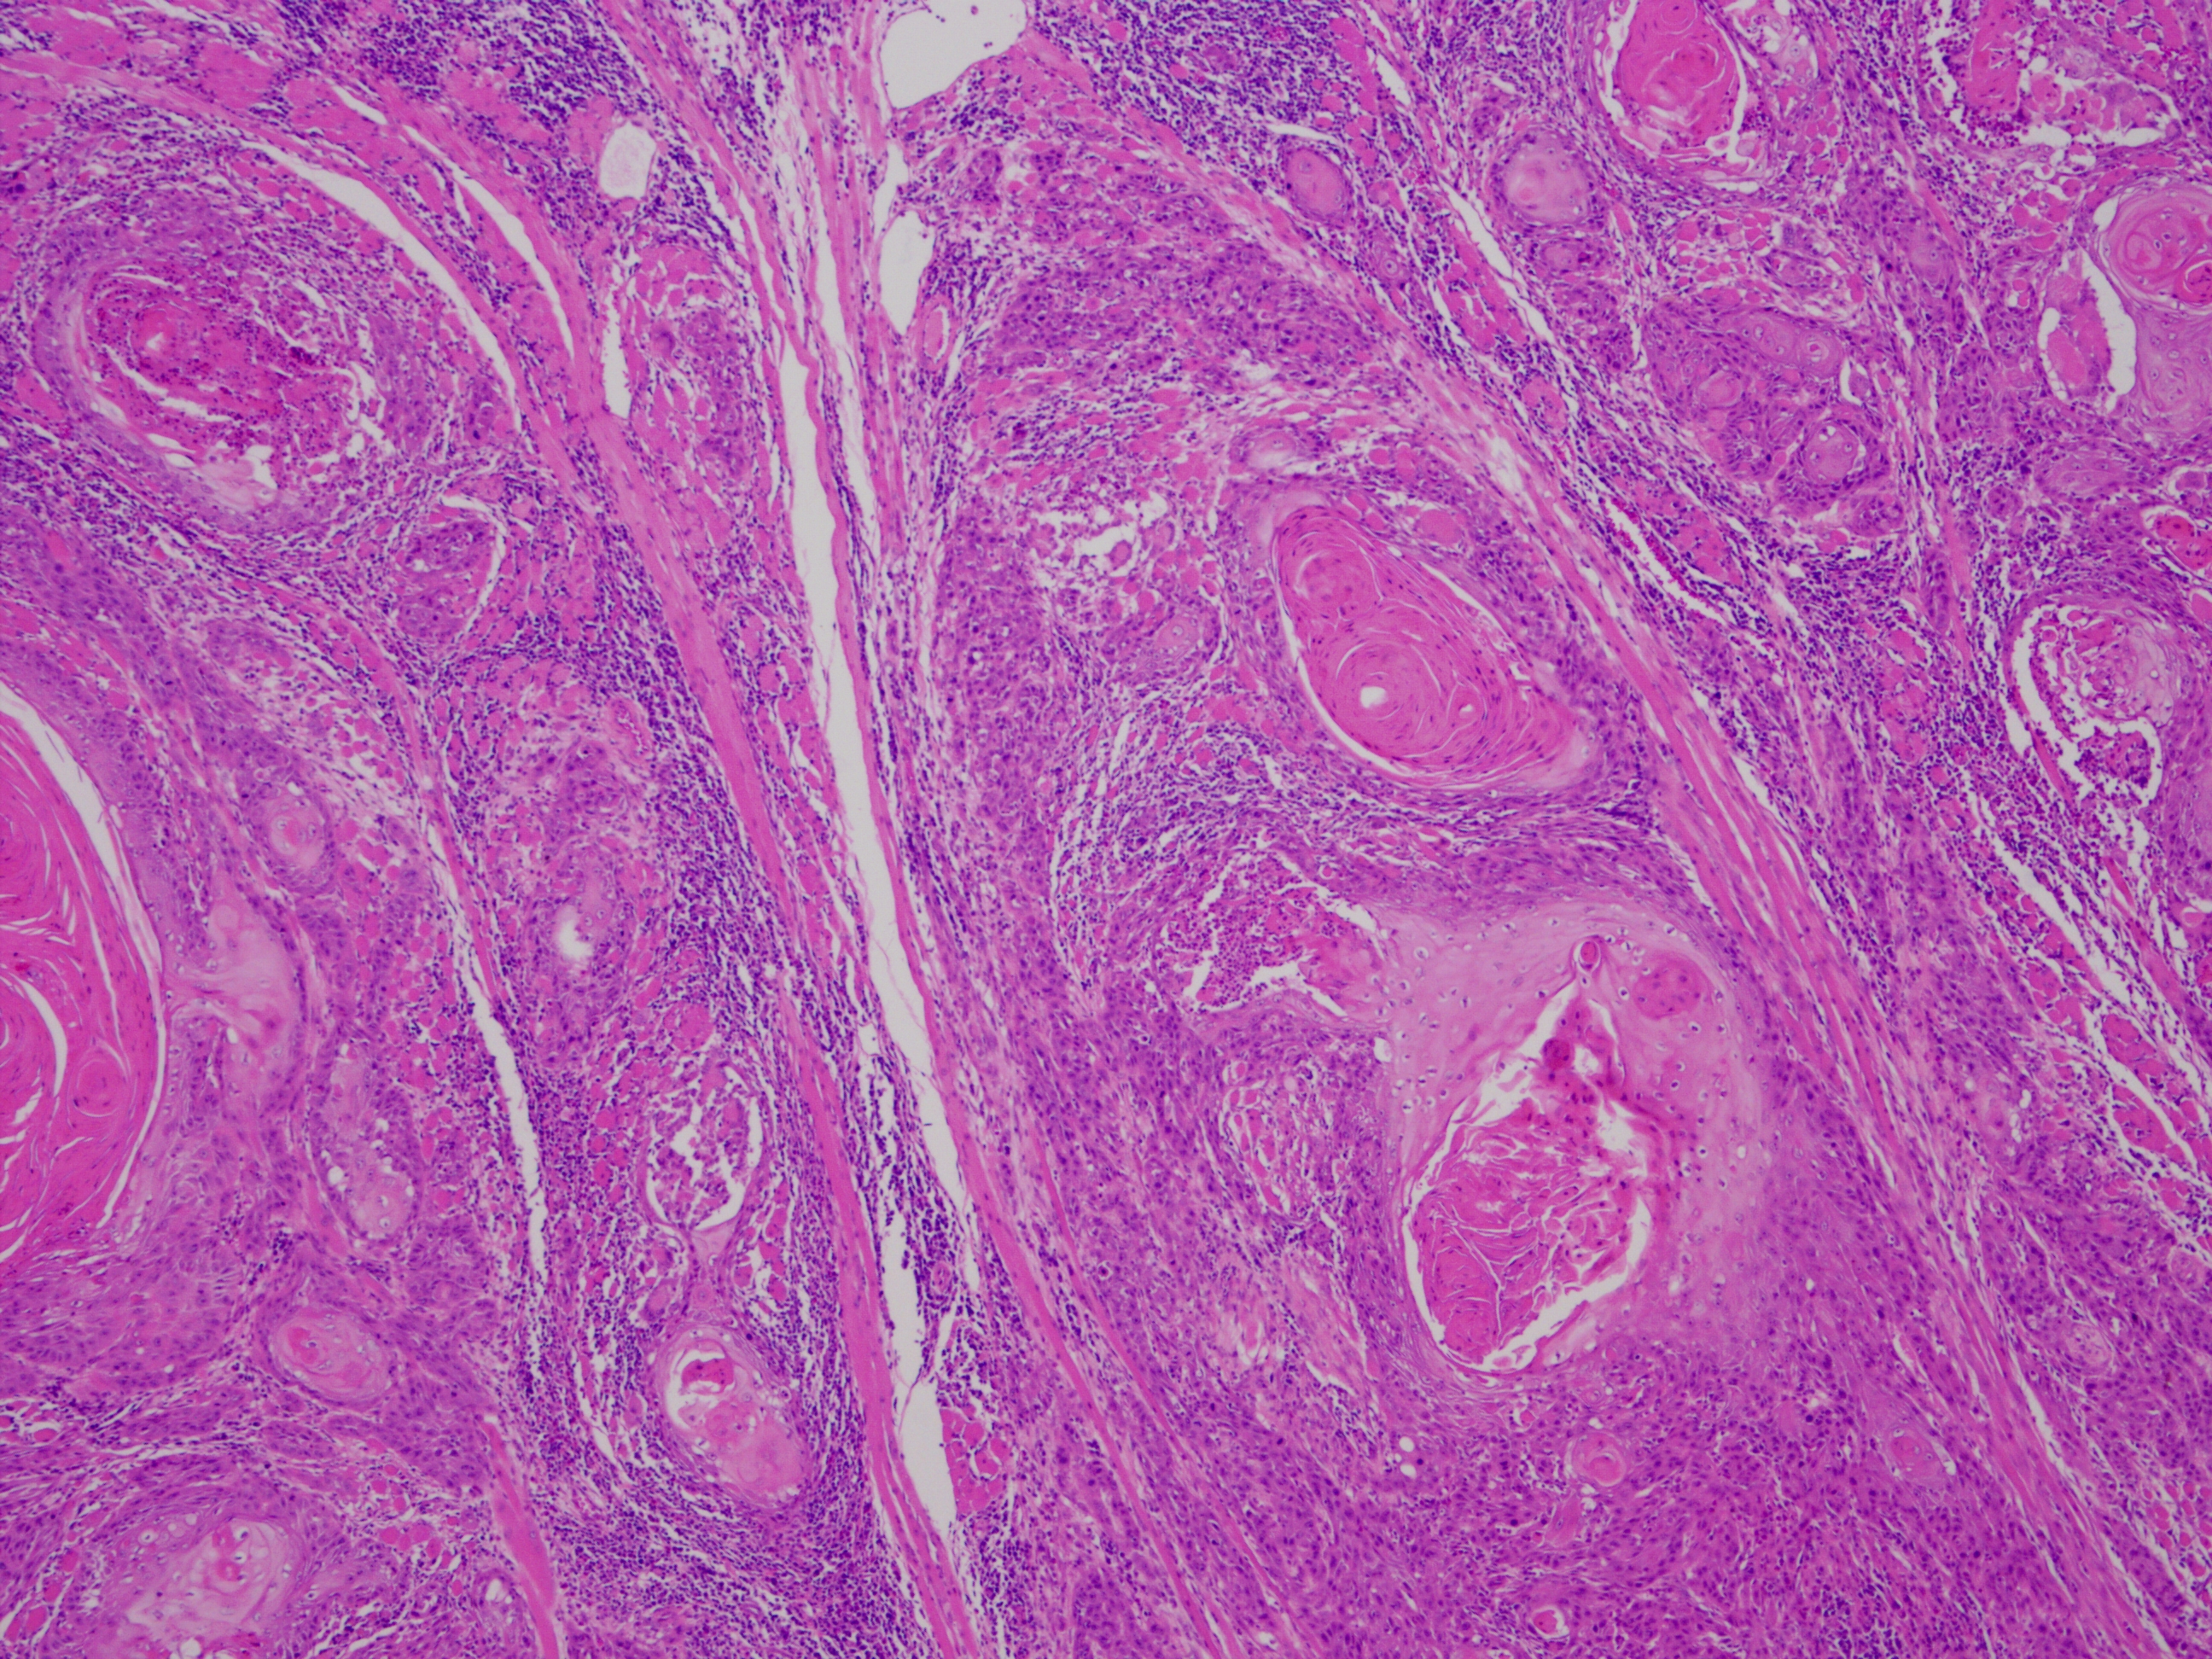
Above: original magnification ×40.
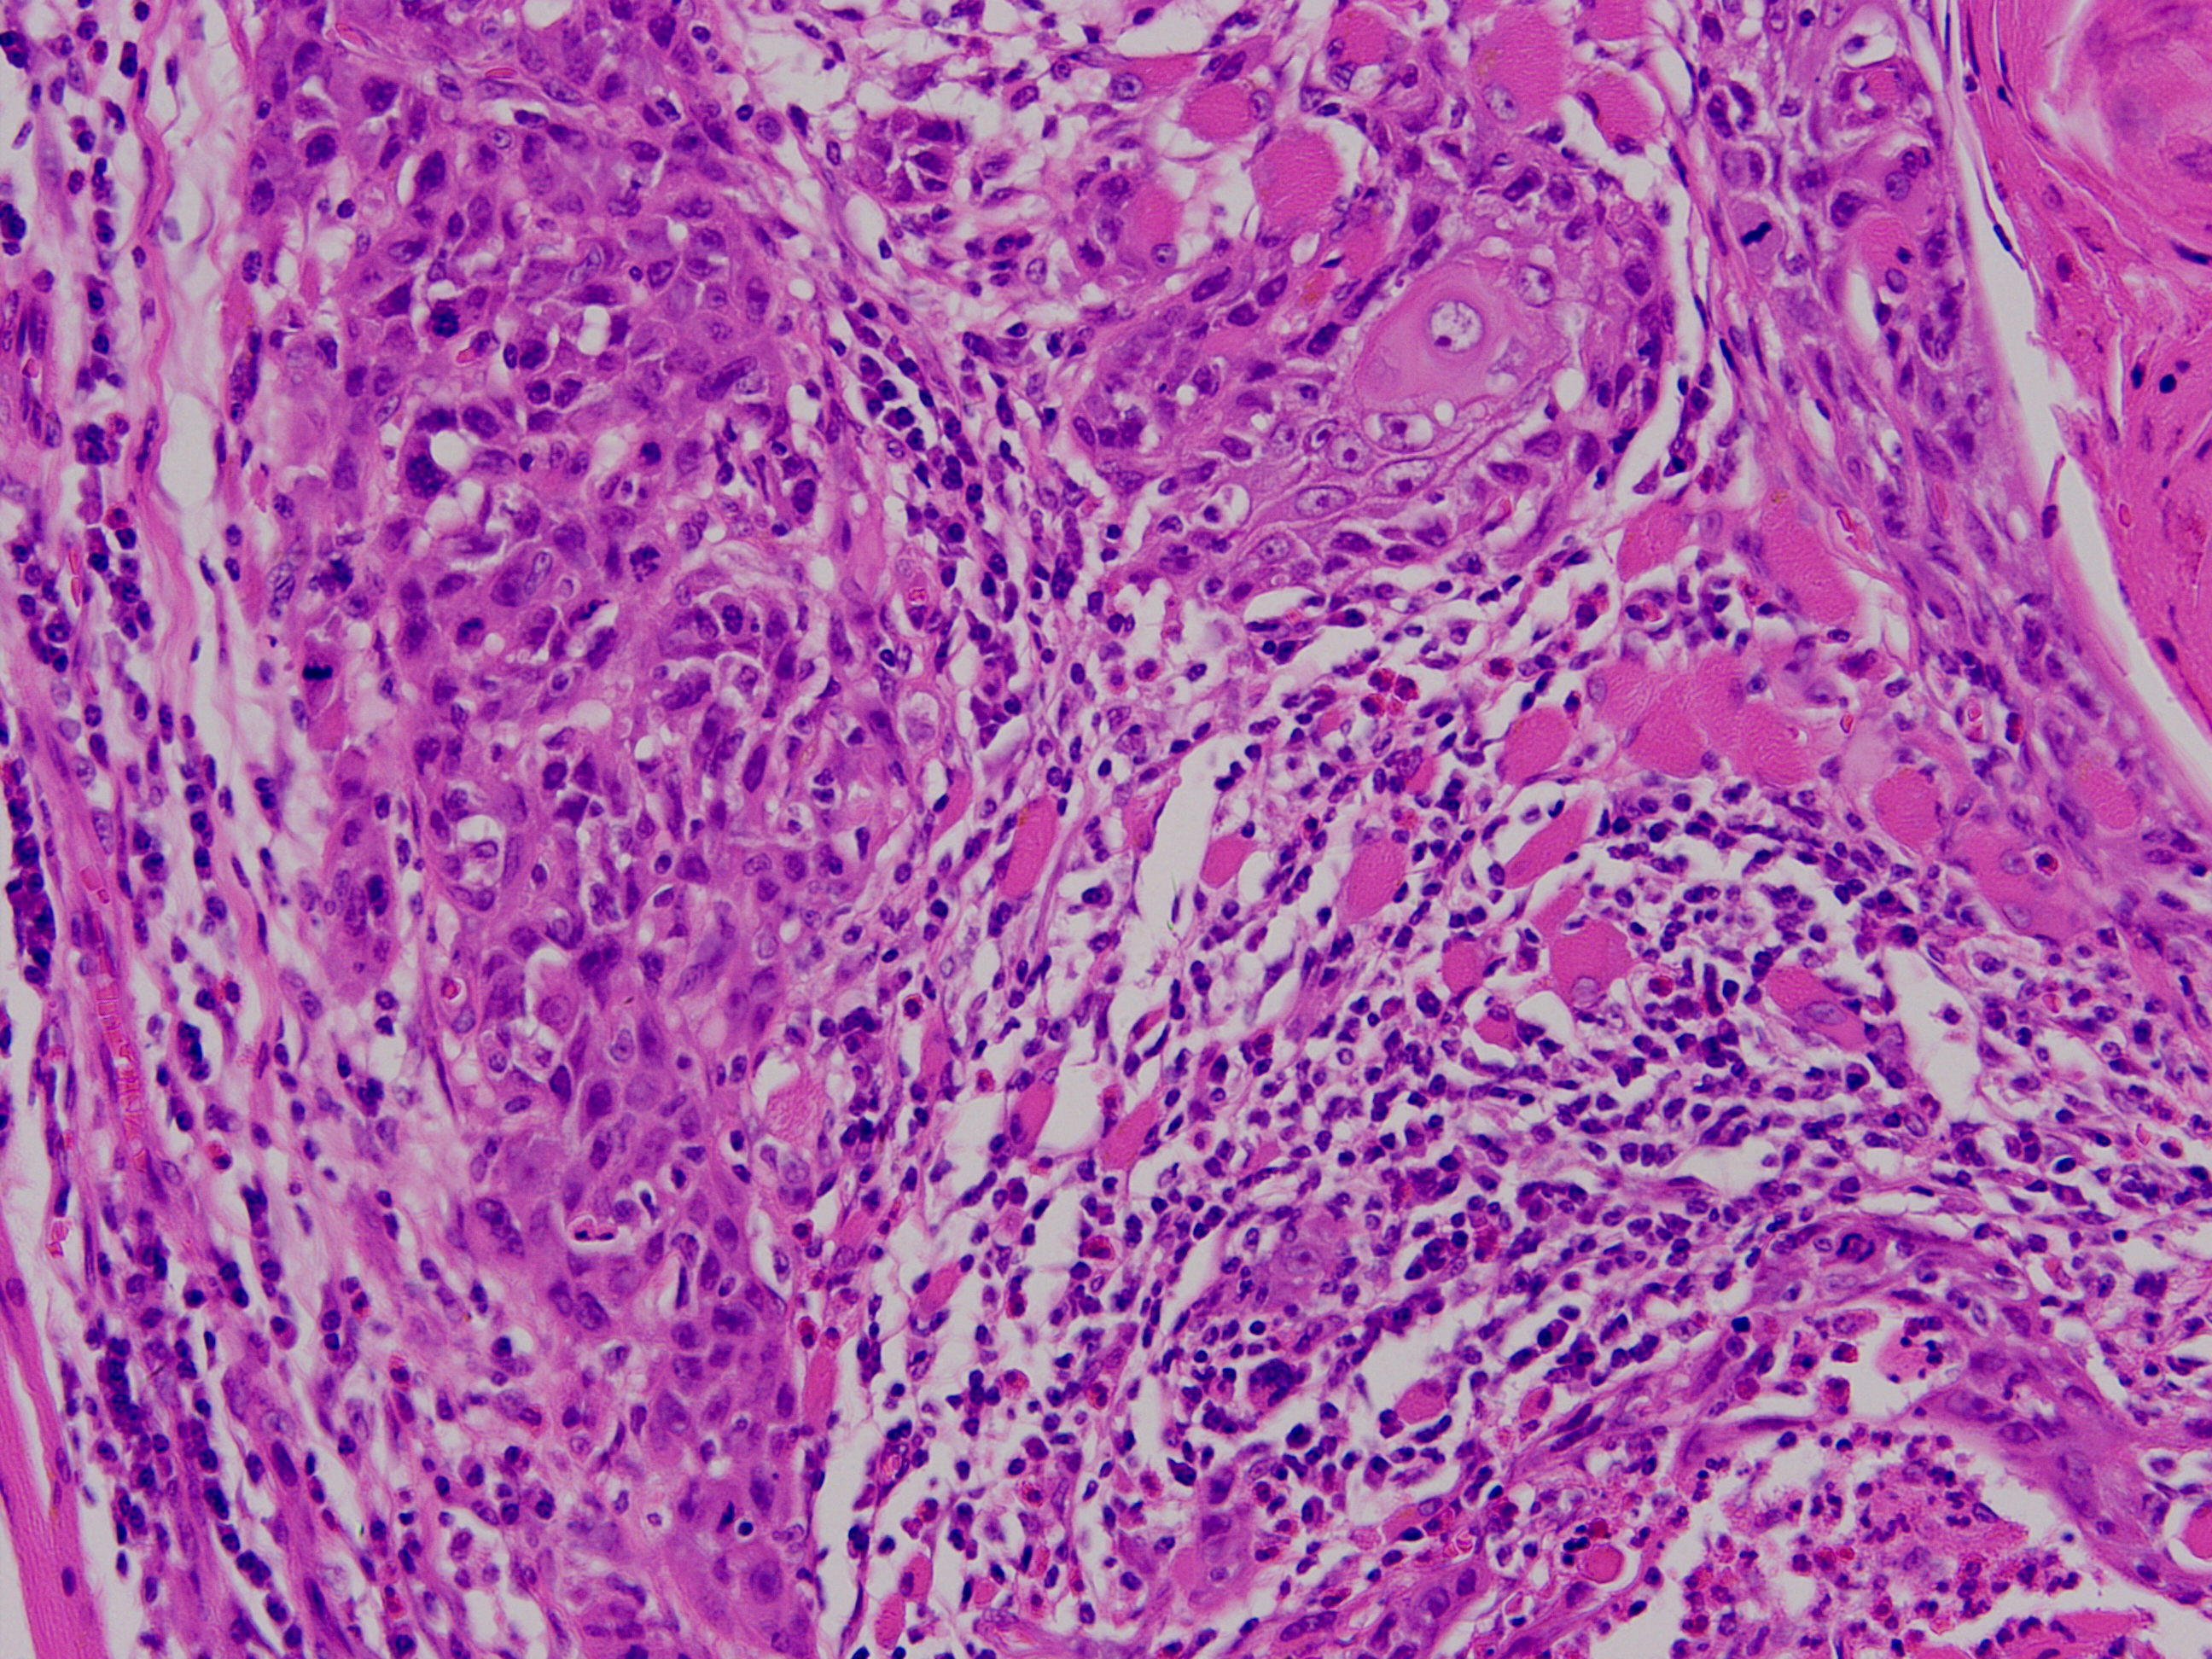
Above: original magnification ×200.
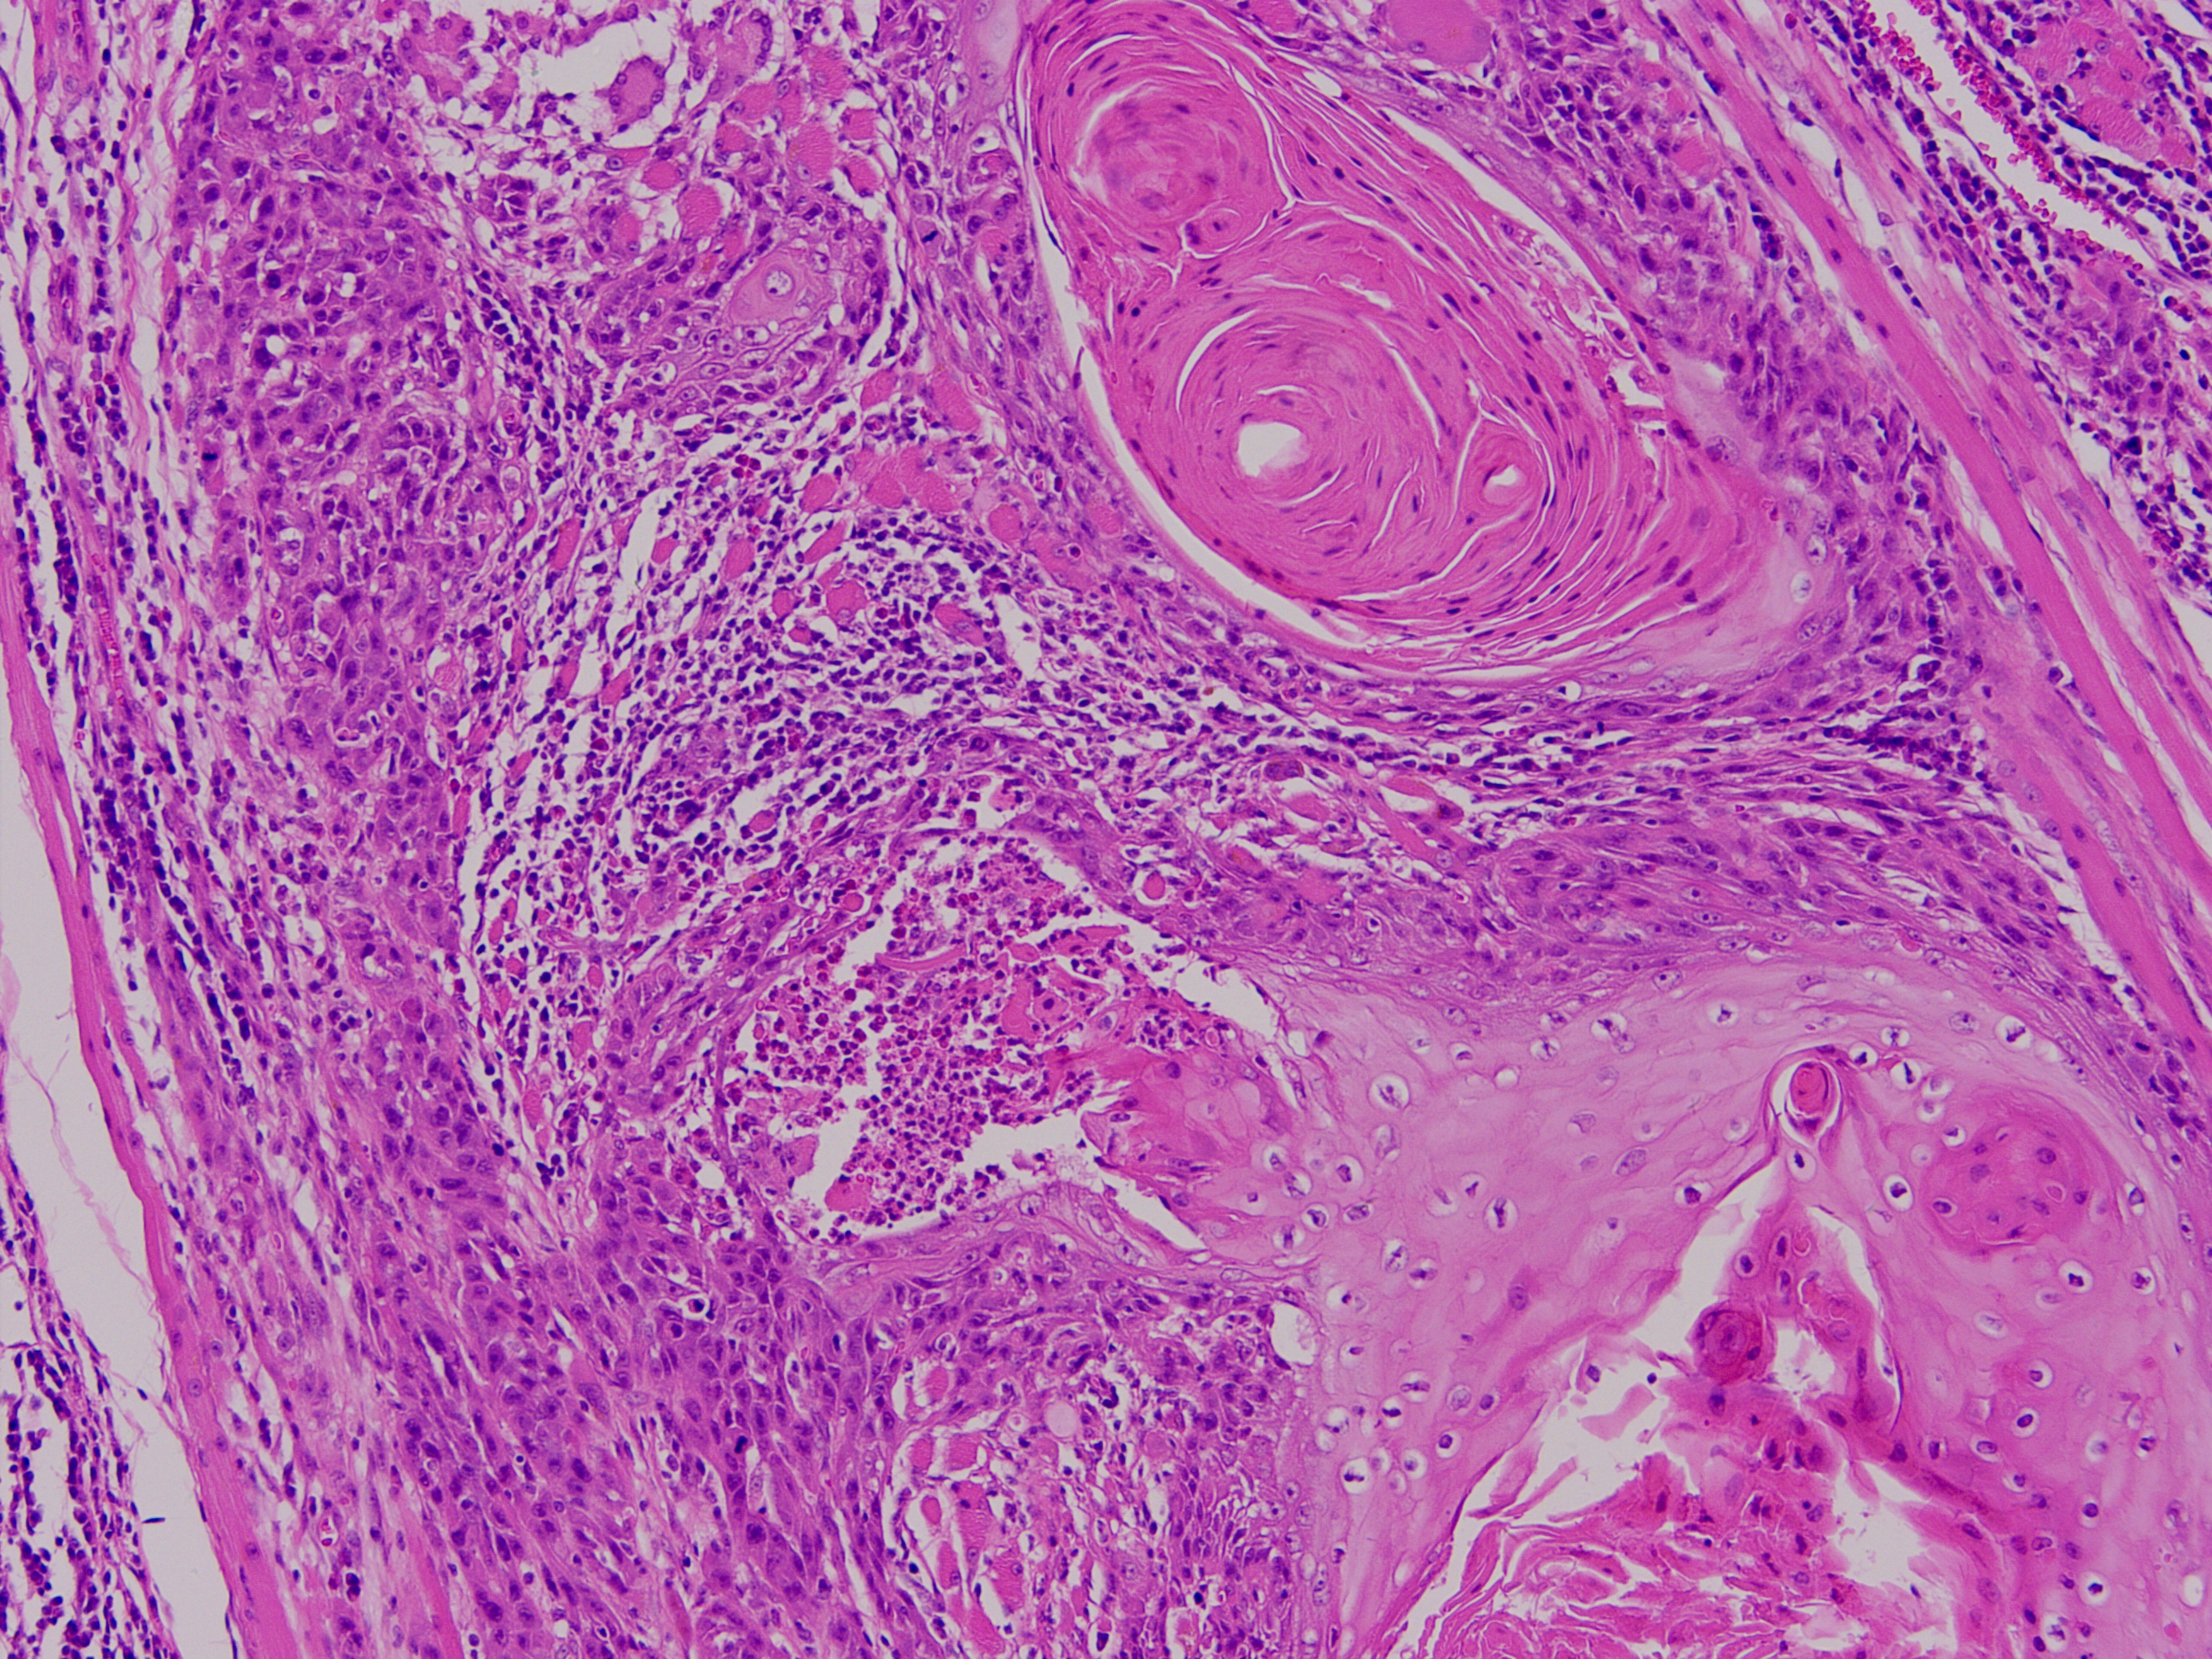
Above: original magnification ×100.
Light microscopy, hematoxylin and eosin stain, tissue from the tongue. In view is the center of the lesion.
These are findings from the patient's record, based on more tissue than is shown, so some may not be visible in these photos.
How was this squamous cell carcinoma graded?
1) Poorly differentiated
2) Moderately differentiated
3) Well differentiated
Moderately differentiated (option 2).
The record shows no perineural invasion, intravascular tumor emboli or metastasis to head and neck lymph nodes. The surgical margin was clear of tumor.